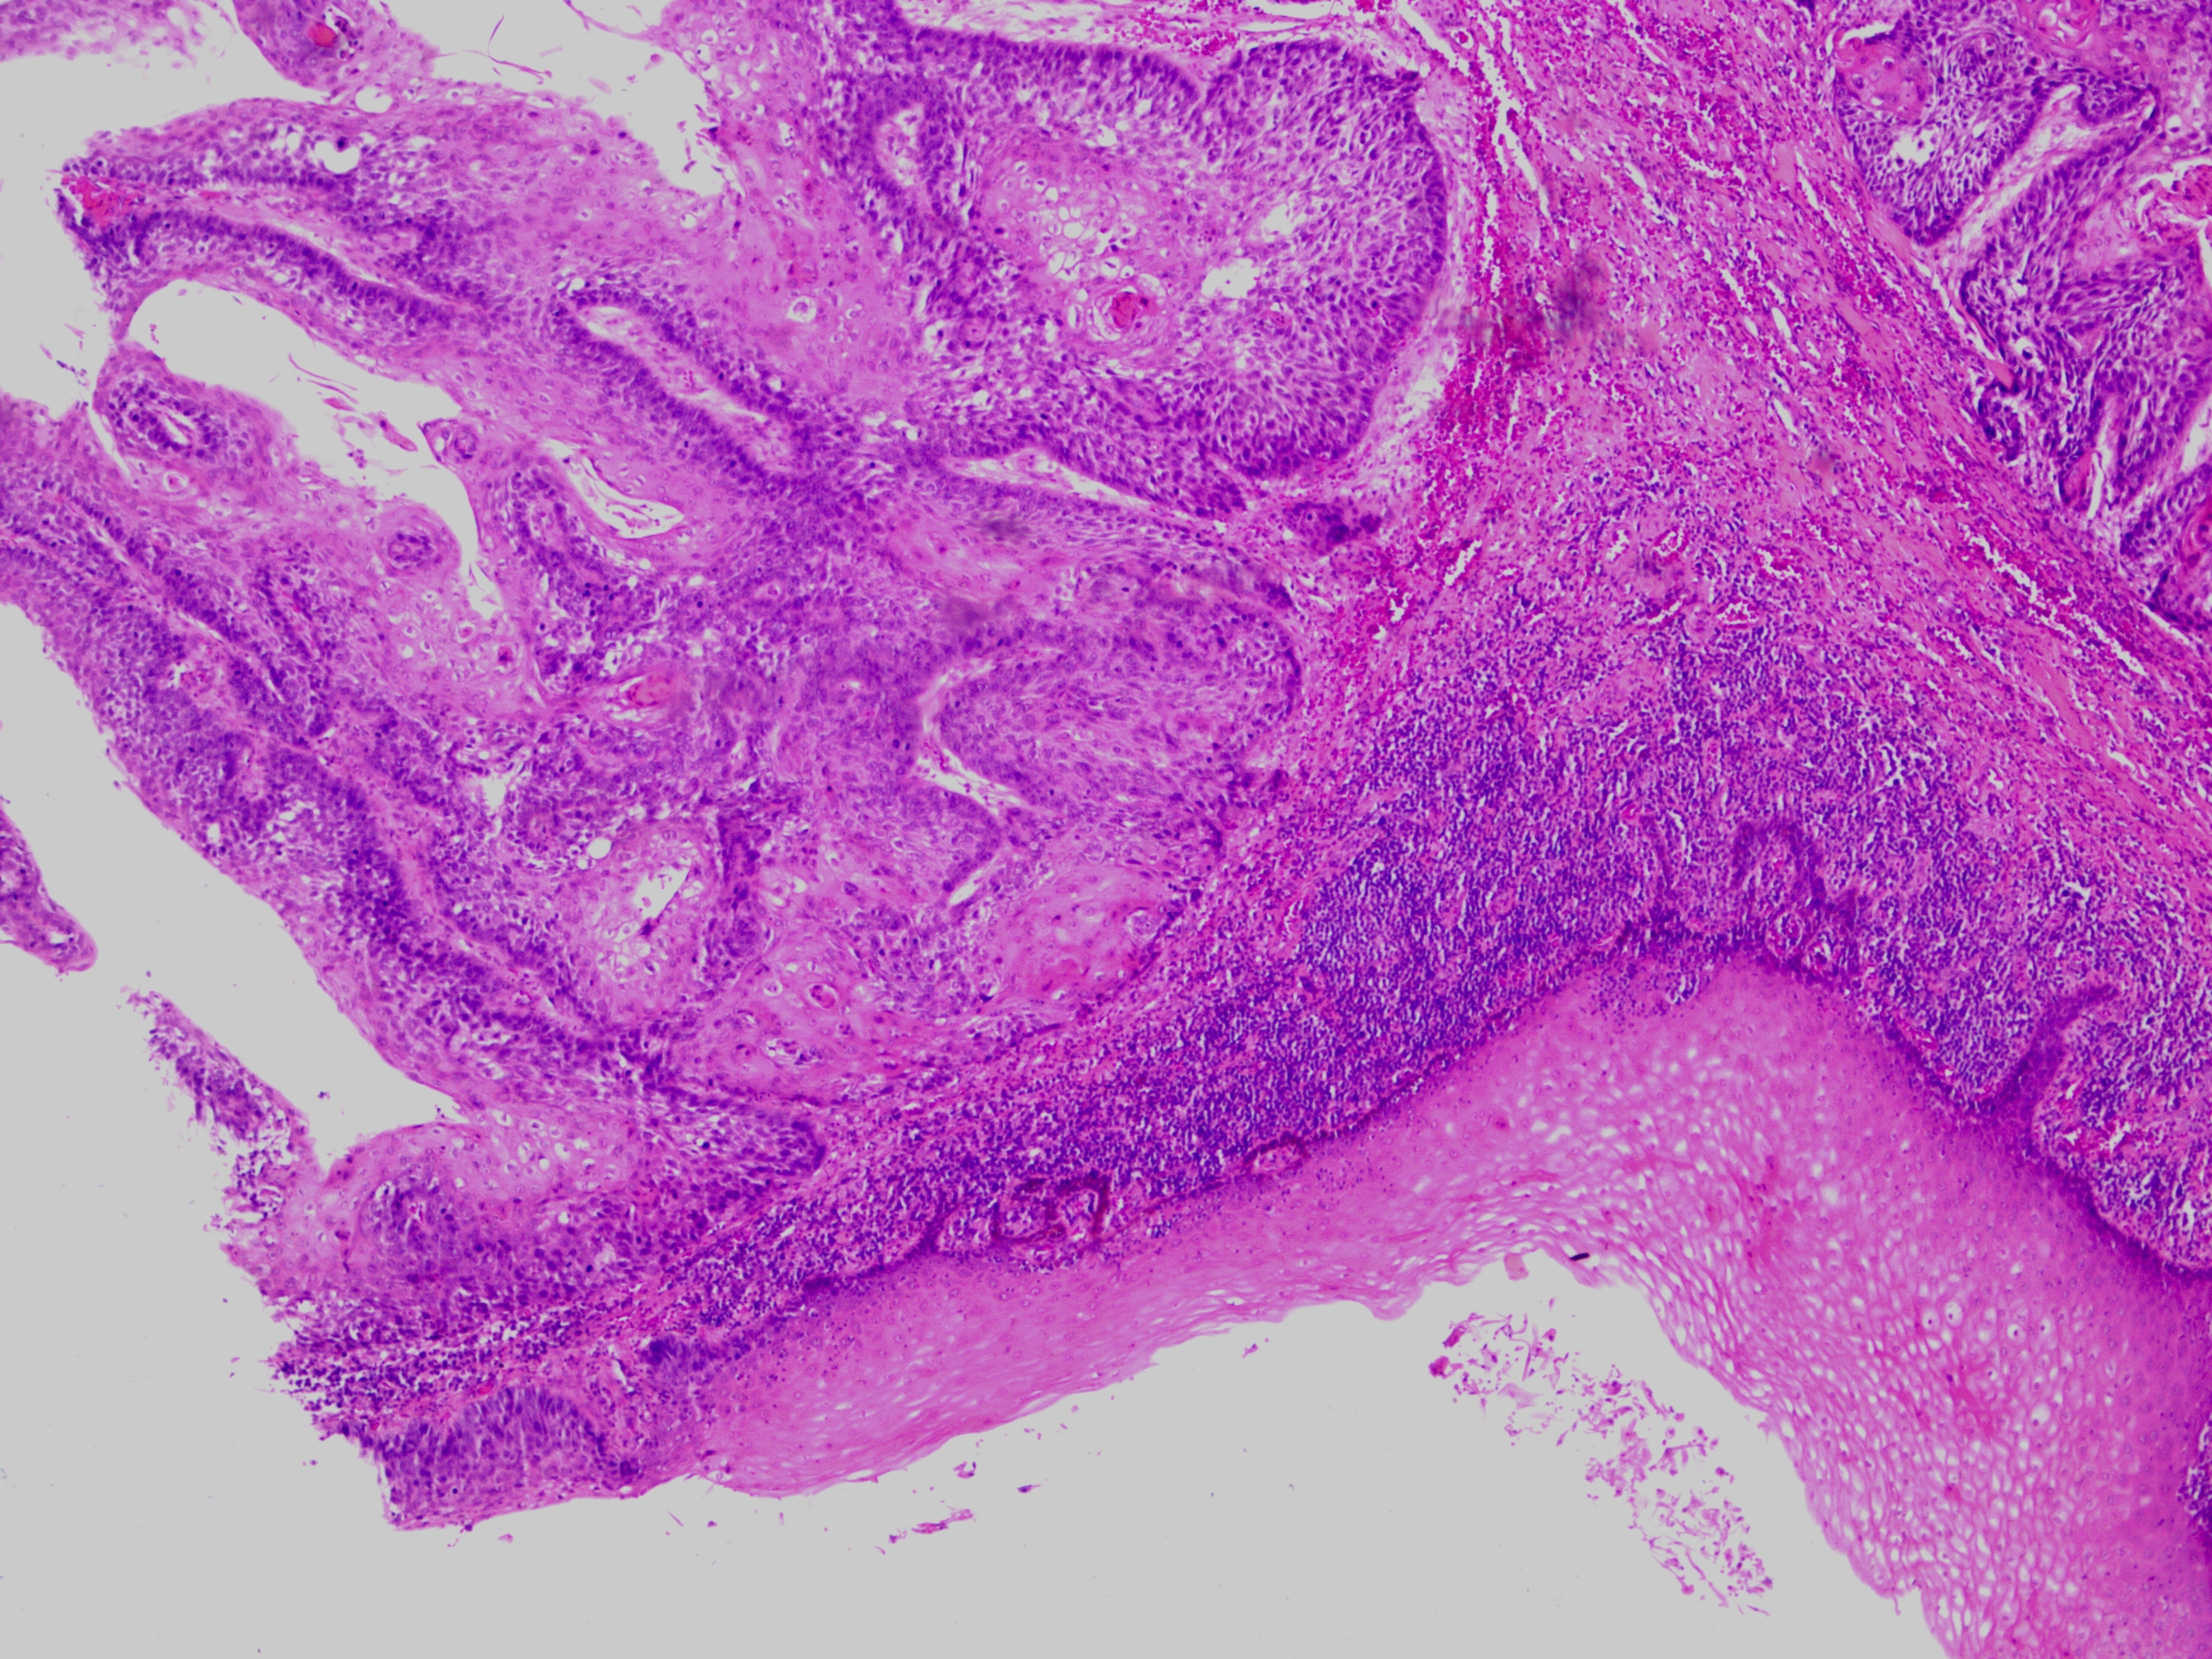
(H&E, 4× objective)
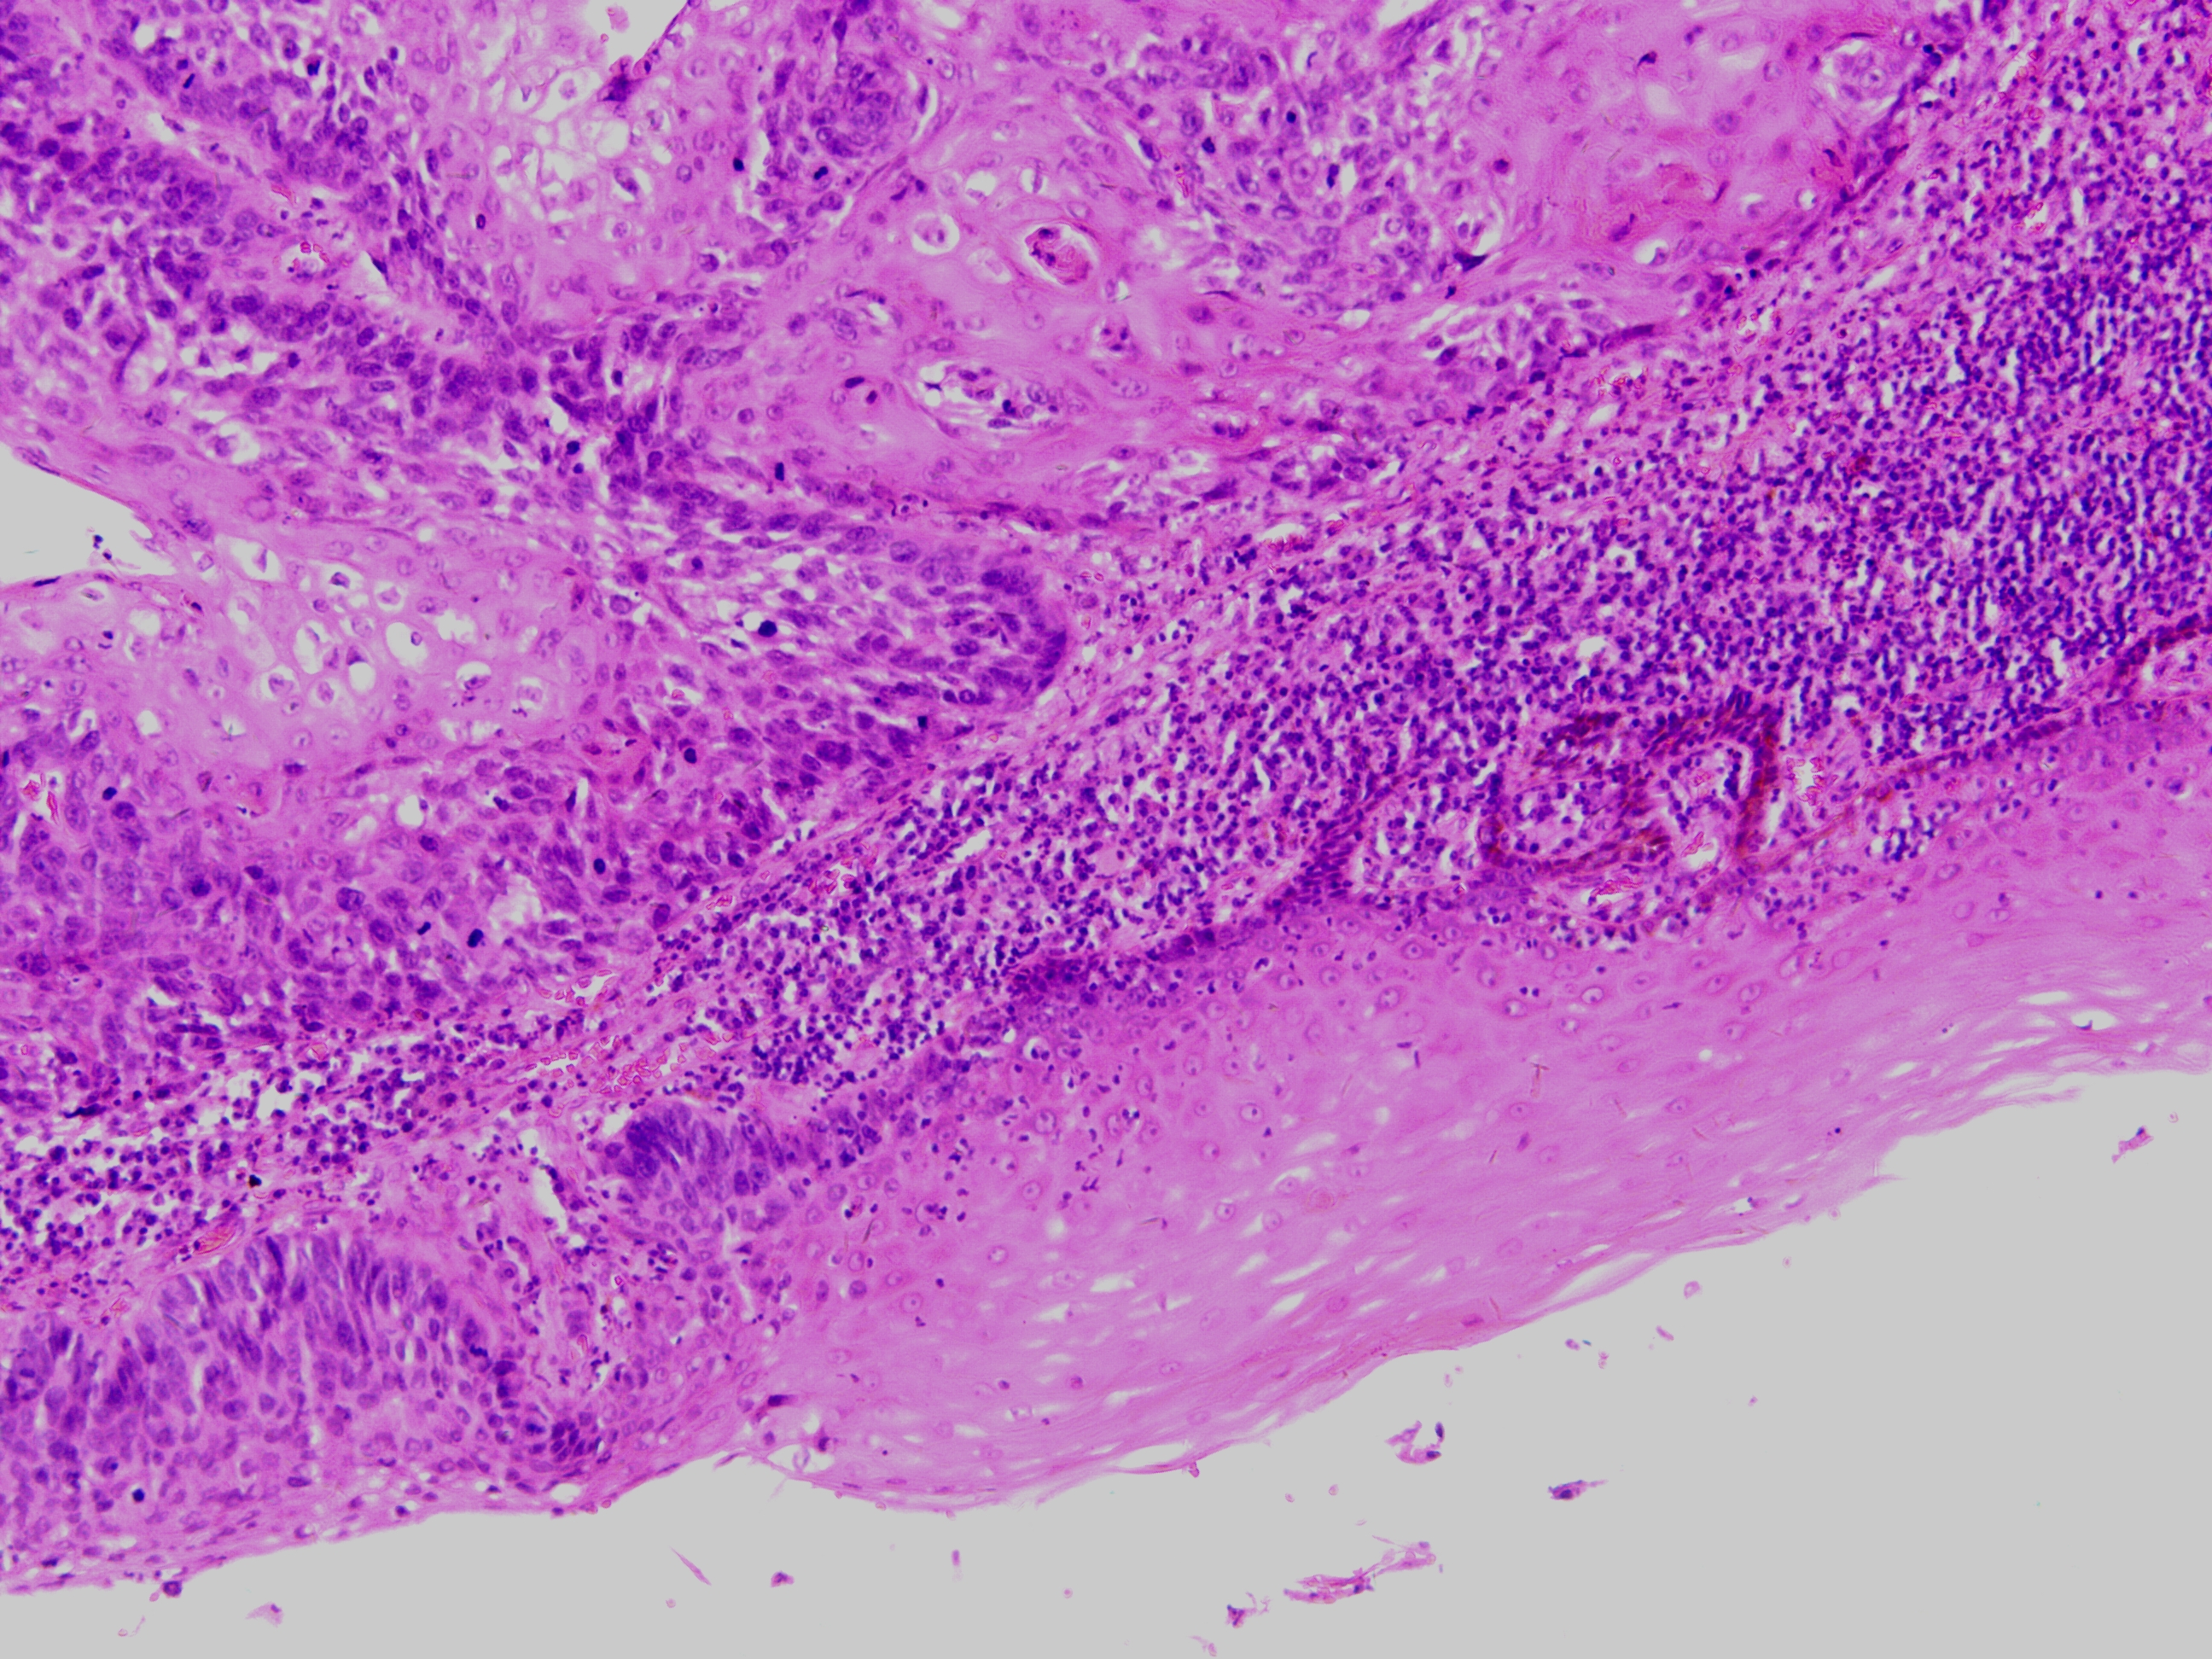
(H&E, 10× objective)
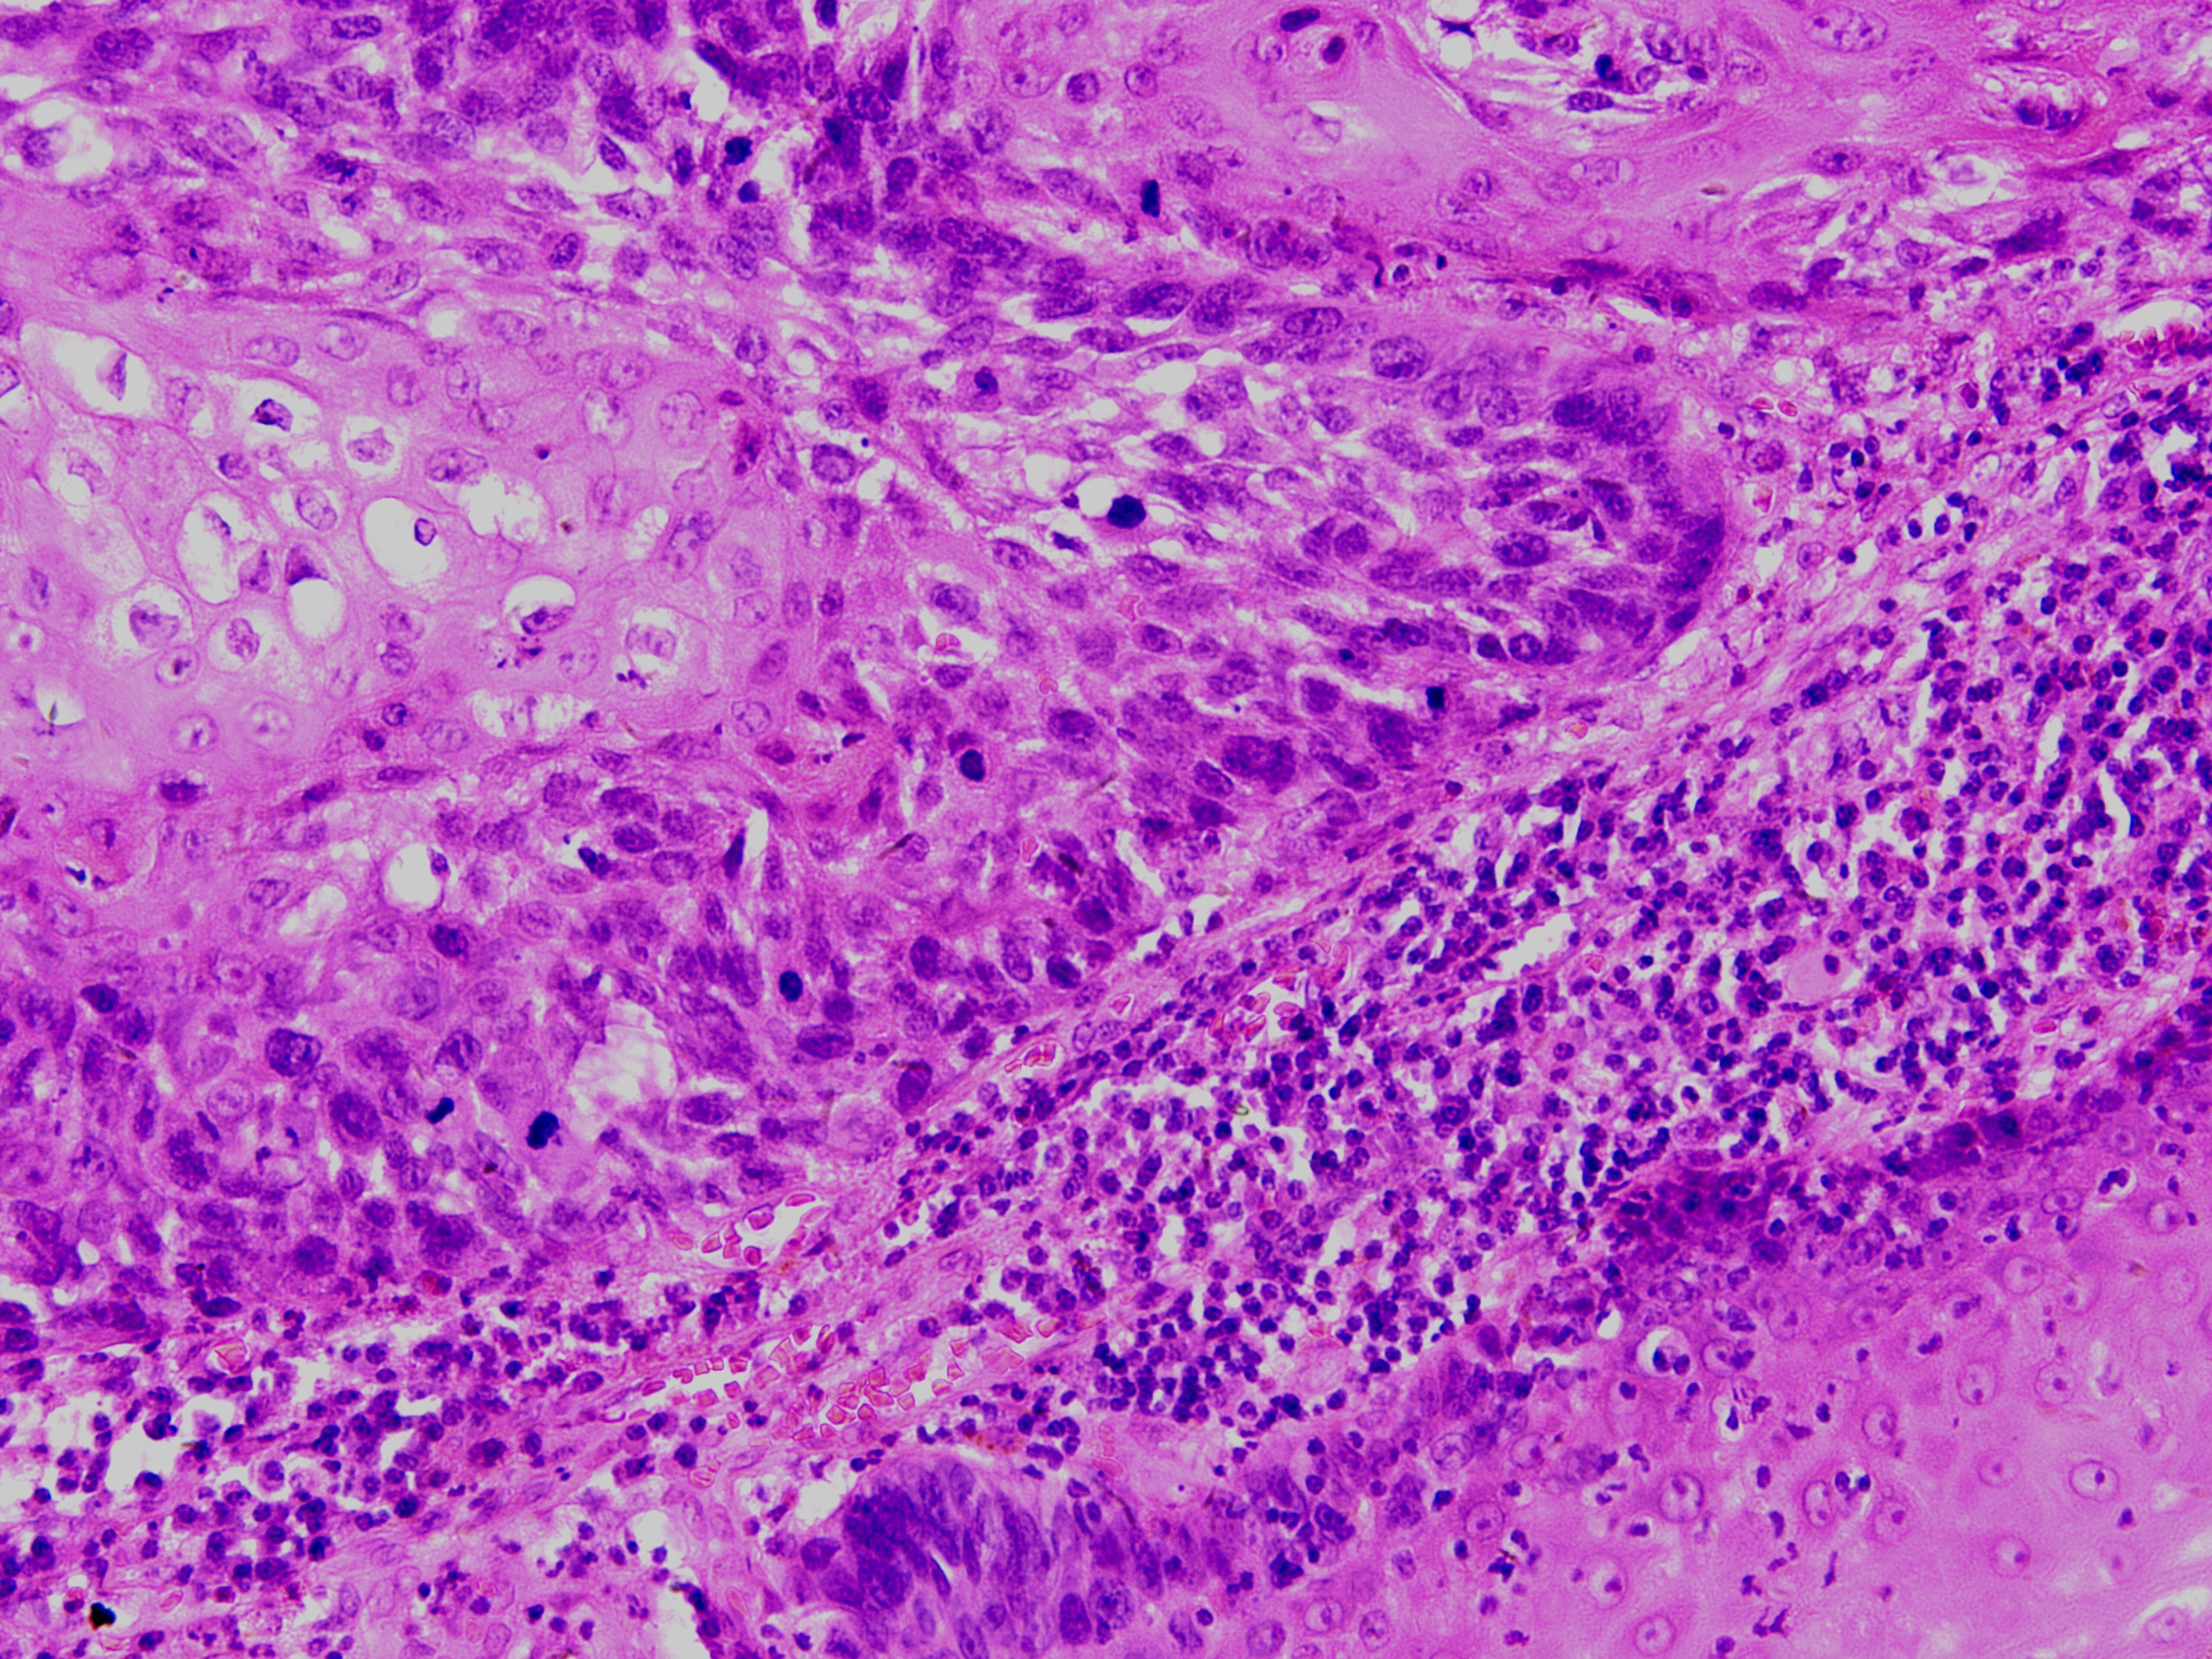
(H&E, 20× objective)
Hematoxylin and eosin section from the oral cavity or oropharynx, with the lesion photographed through the microscope.
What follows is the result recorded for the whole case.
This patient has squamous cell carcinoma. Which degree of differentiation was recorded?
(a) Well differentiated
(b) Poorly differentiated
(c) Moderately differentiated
Moderately differentiated (option c).